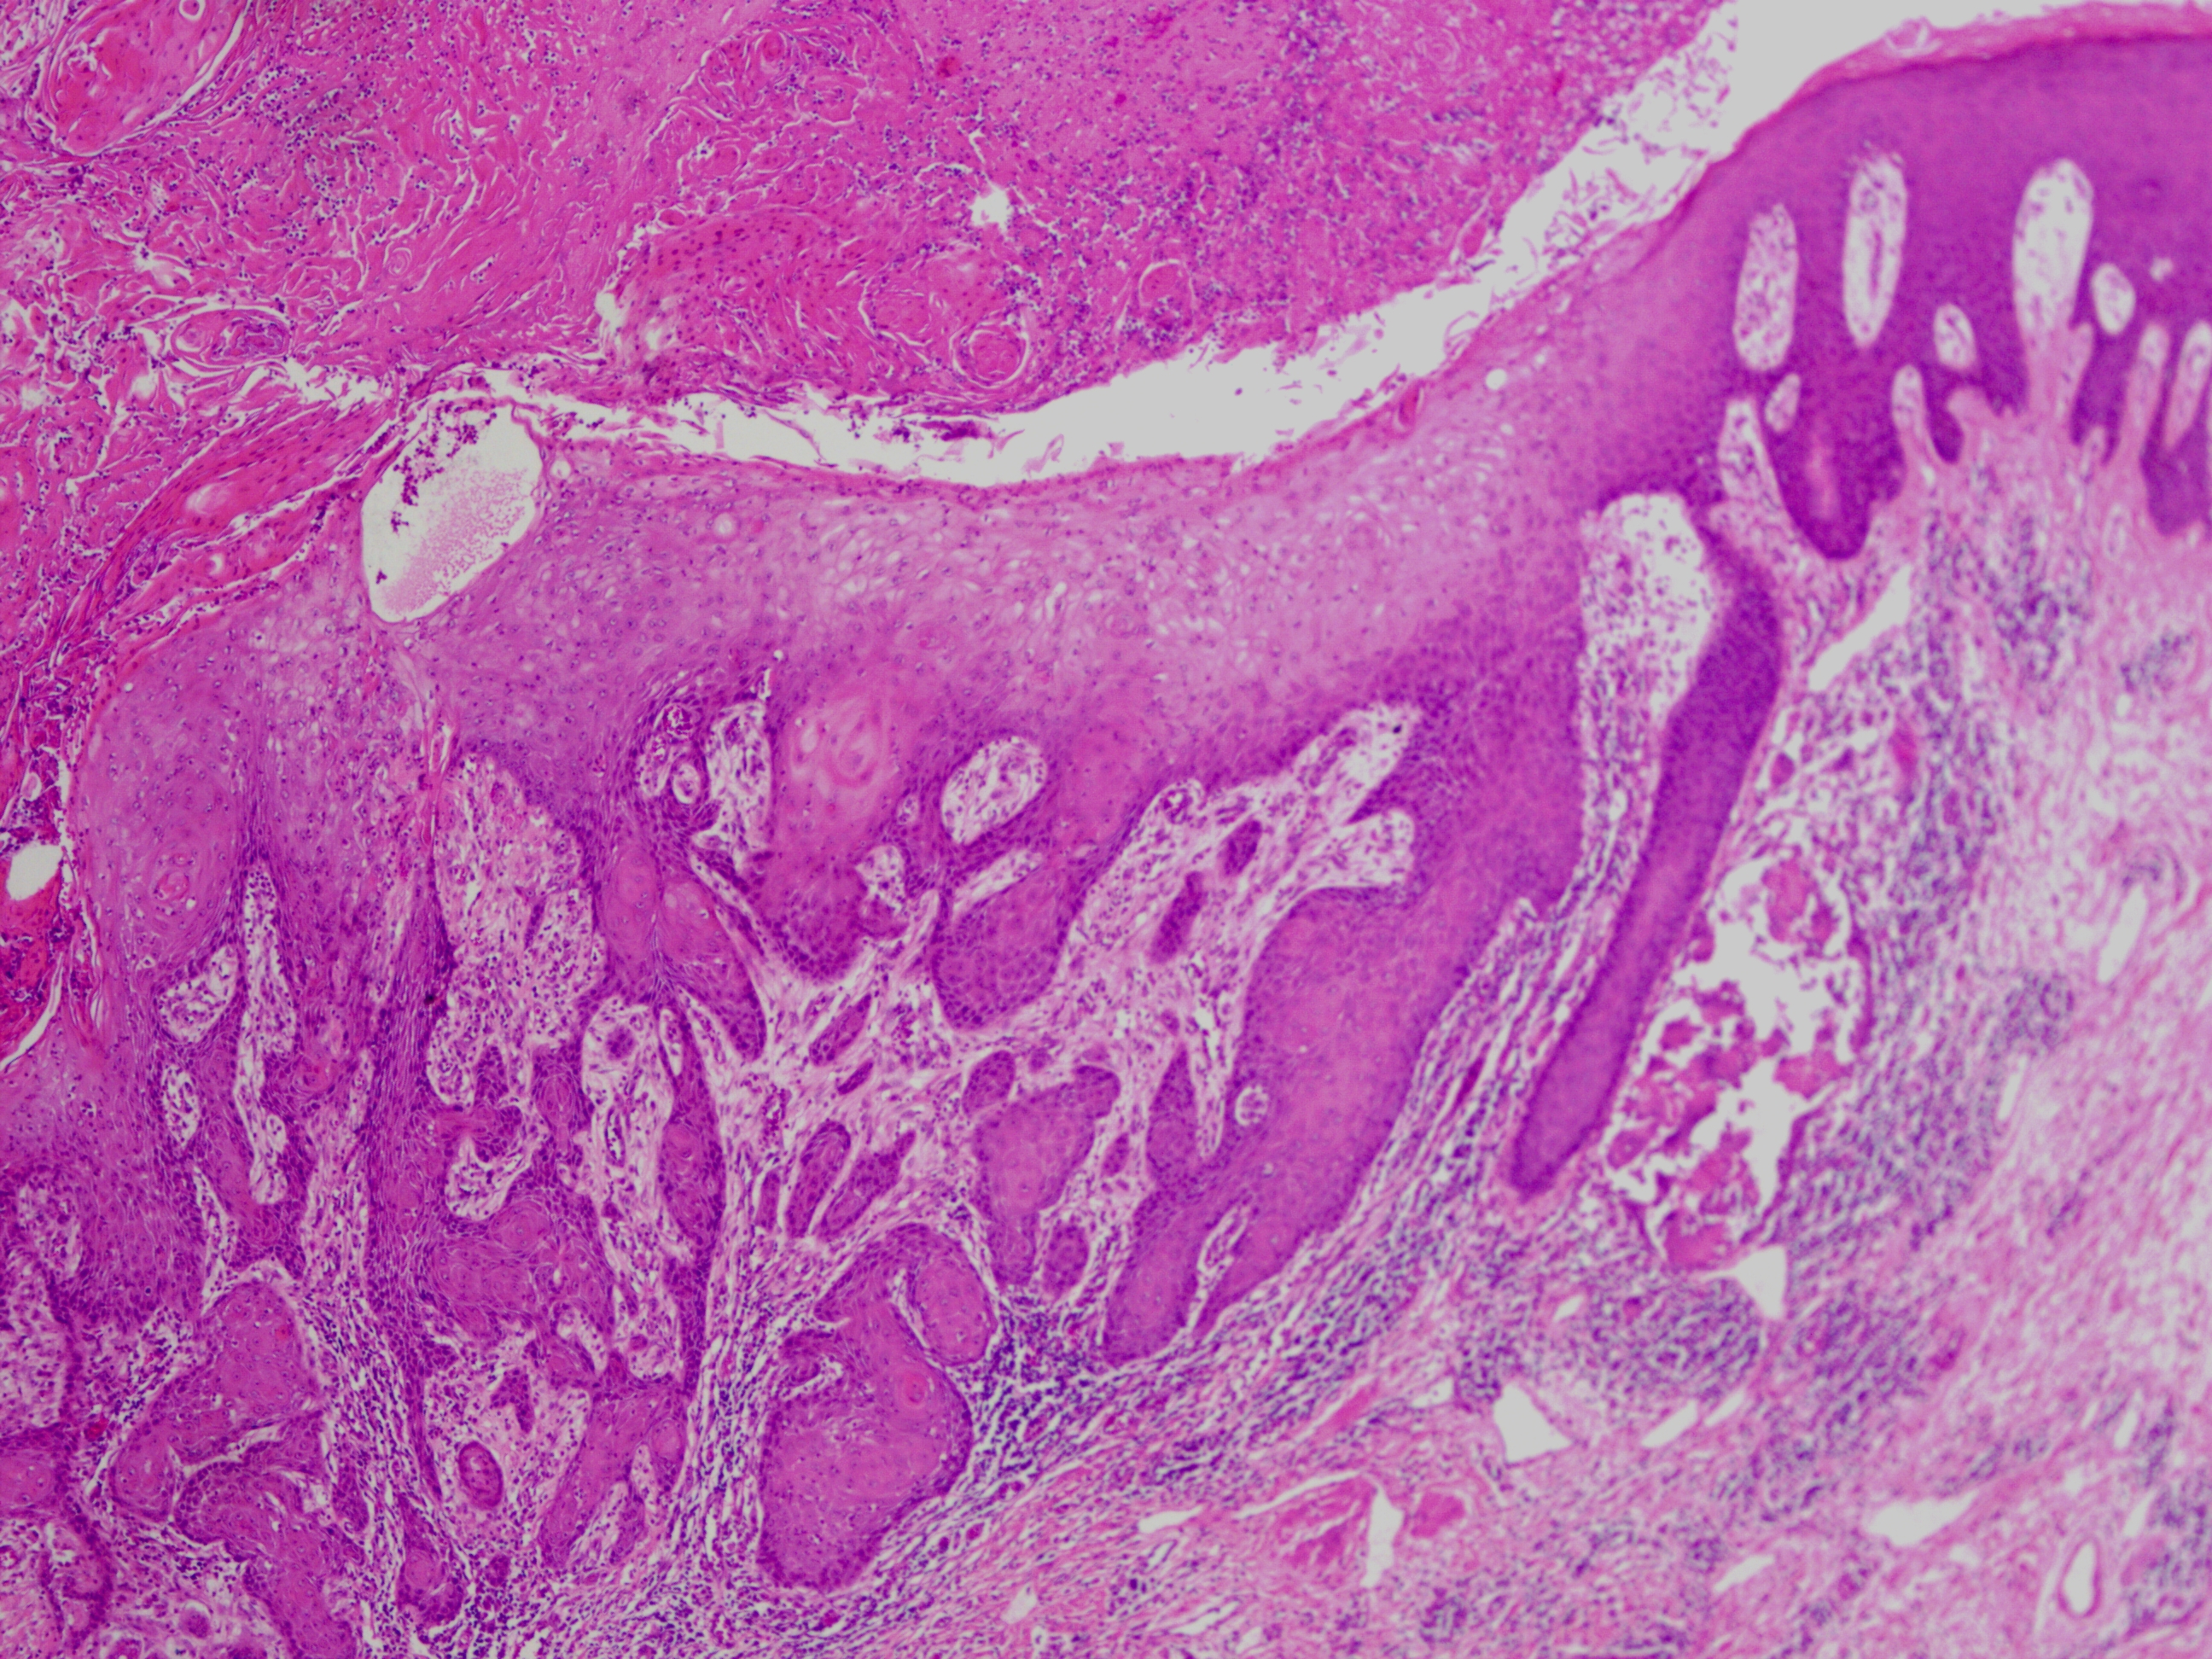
(H&E, ×40)
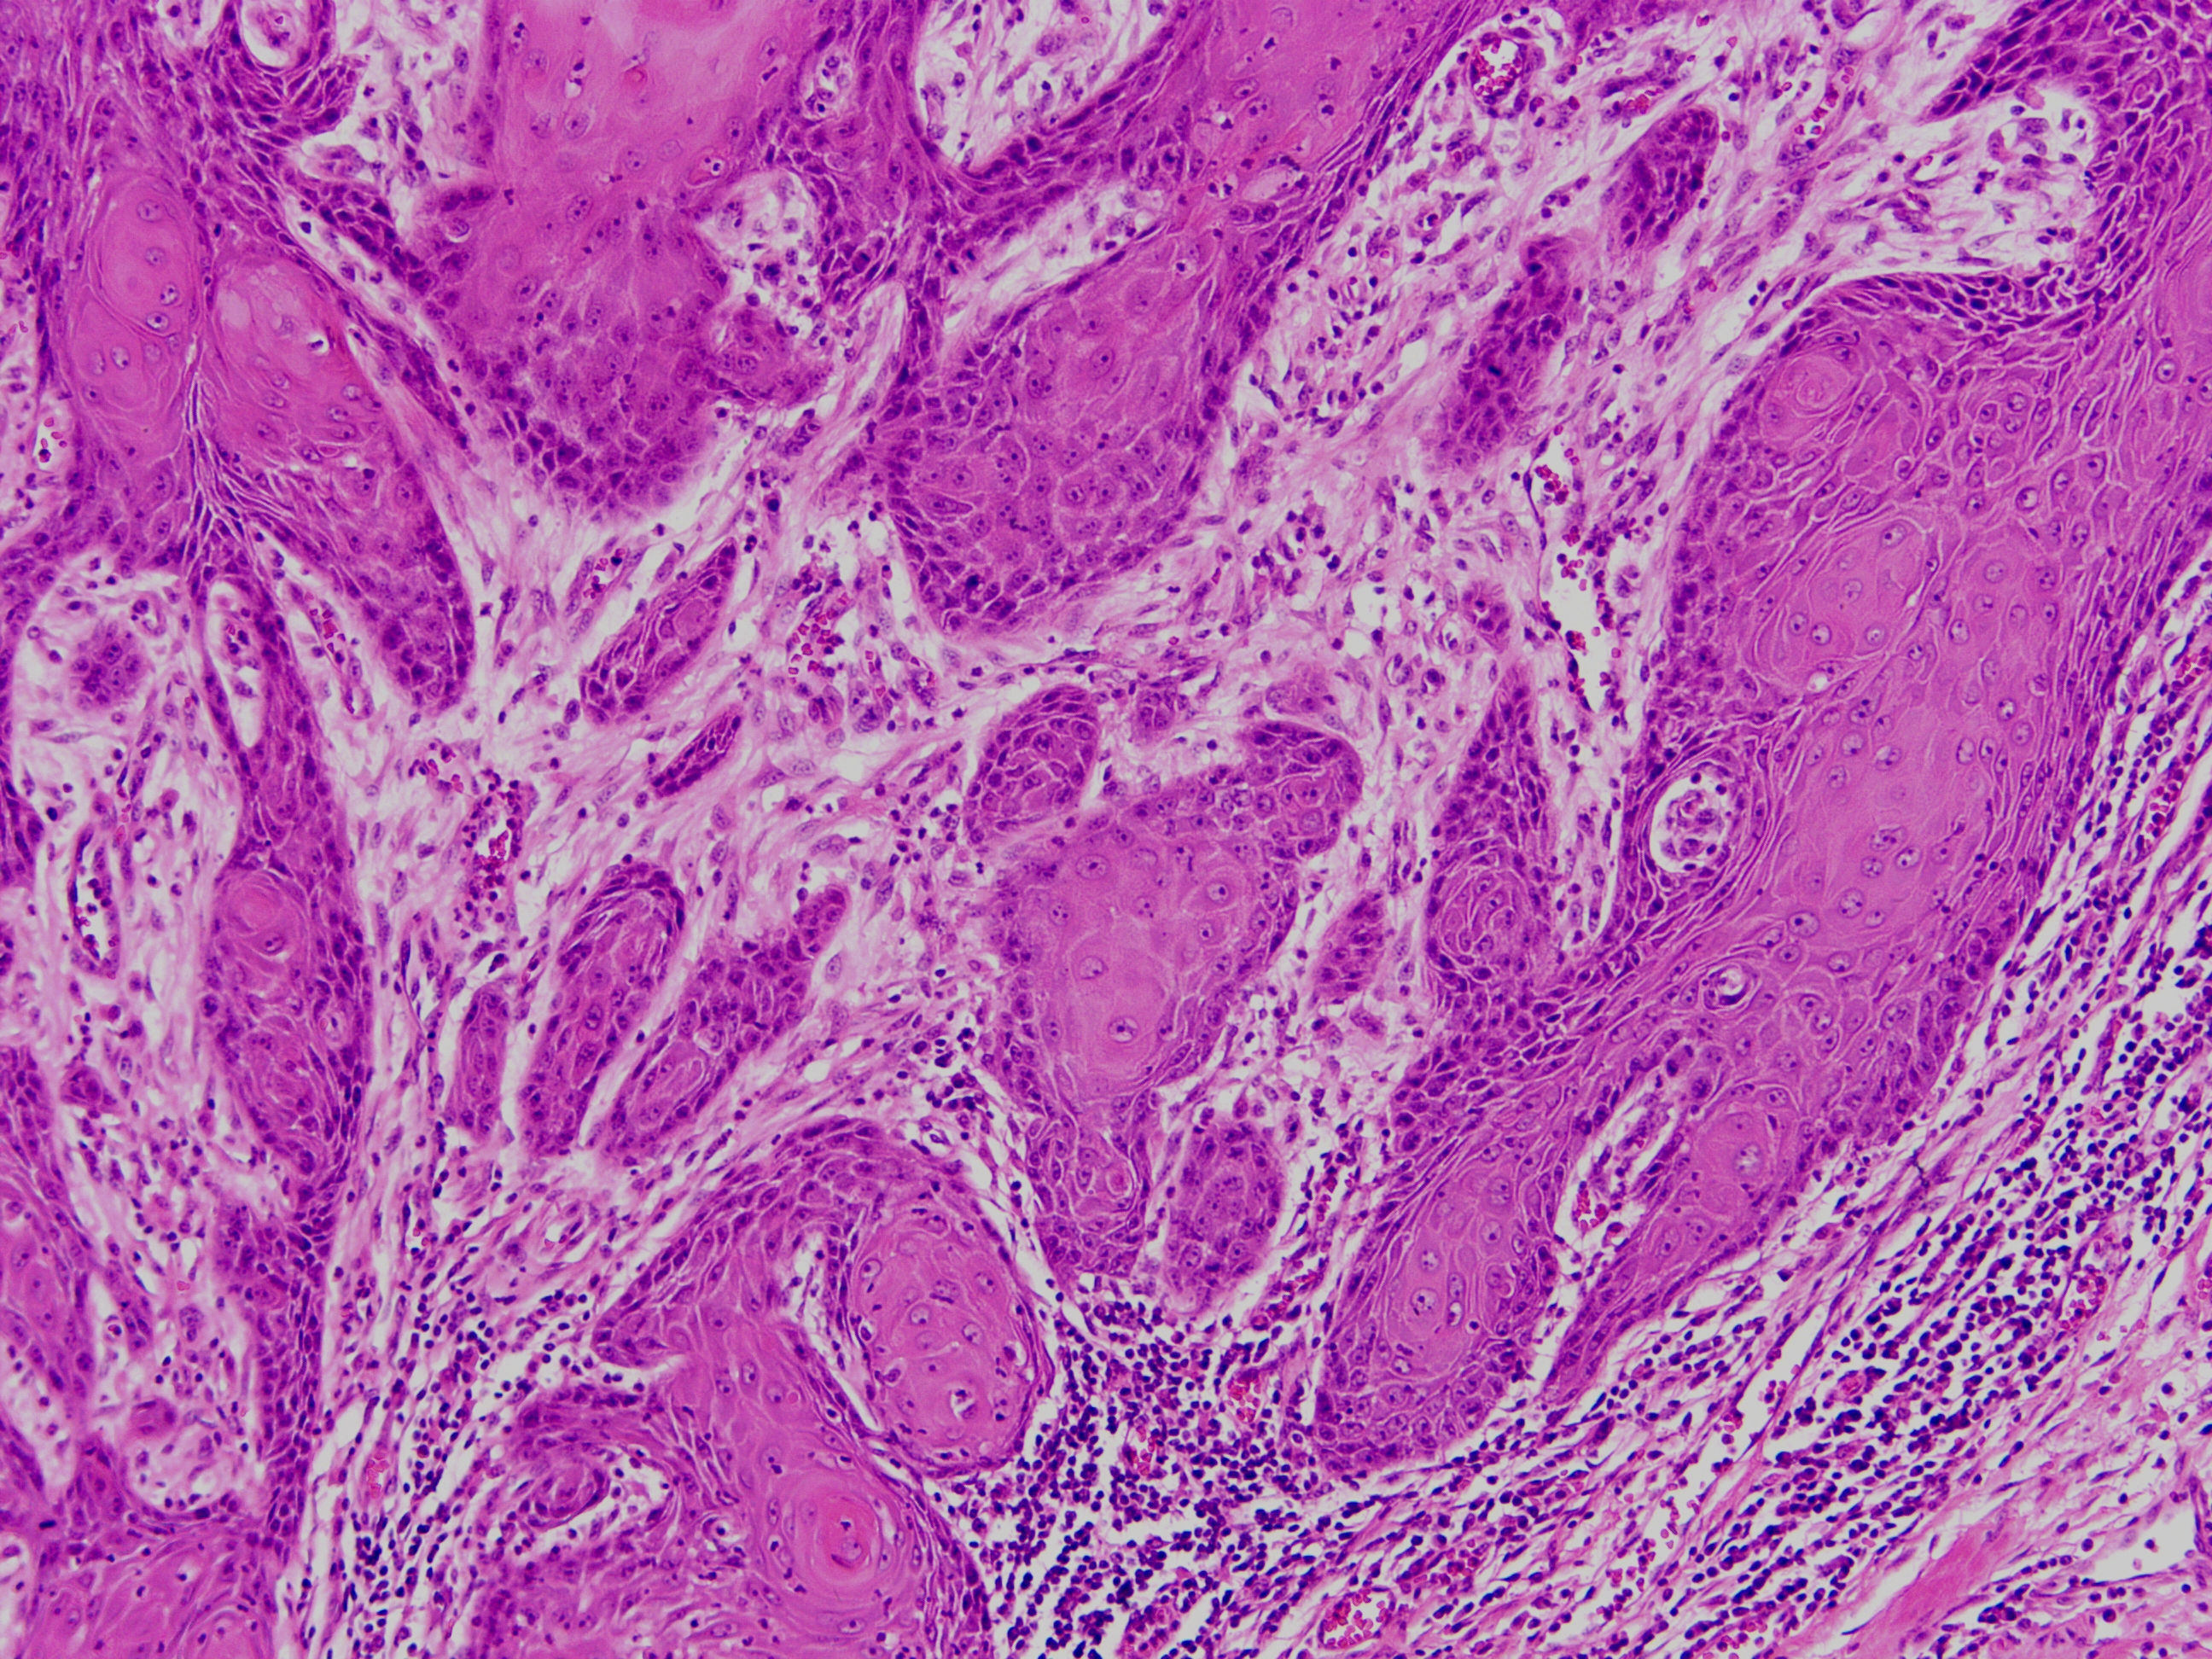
(H&E, ×100)
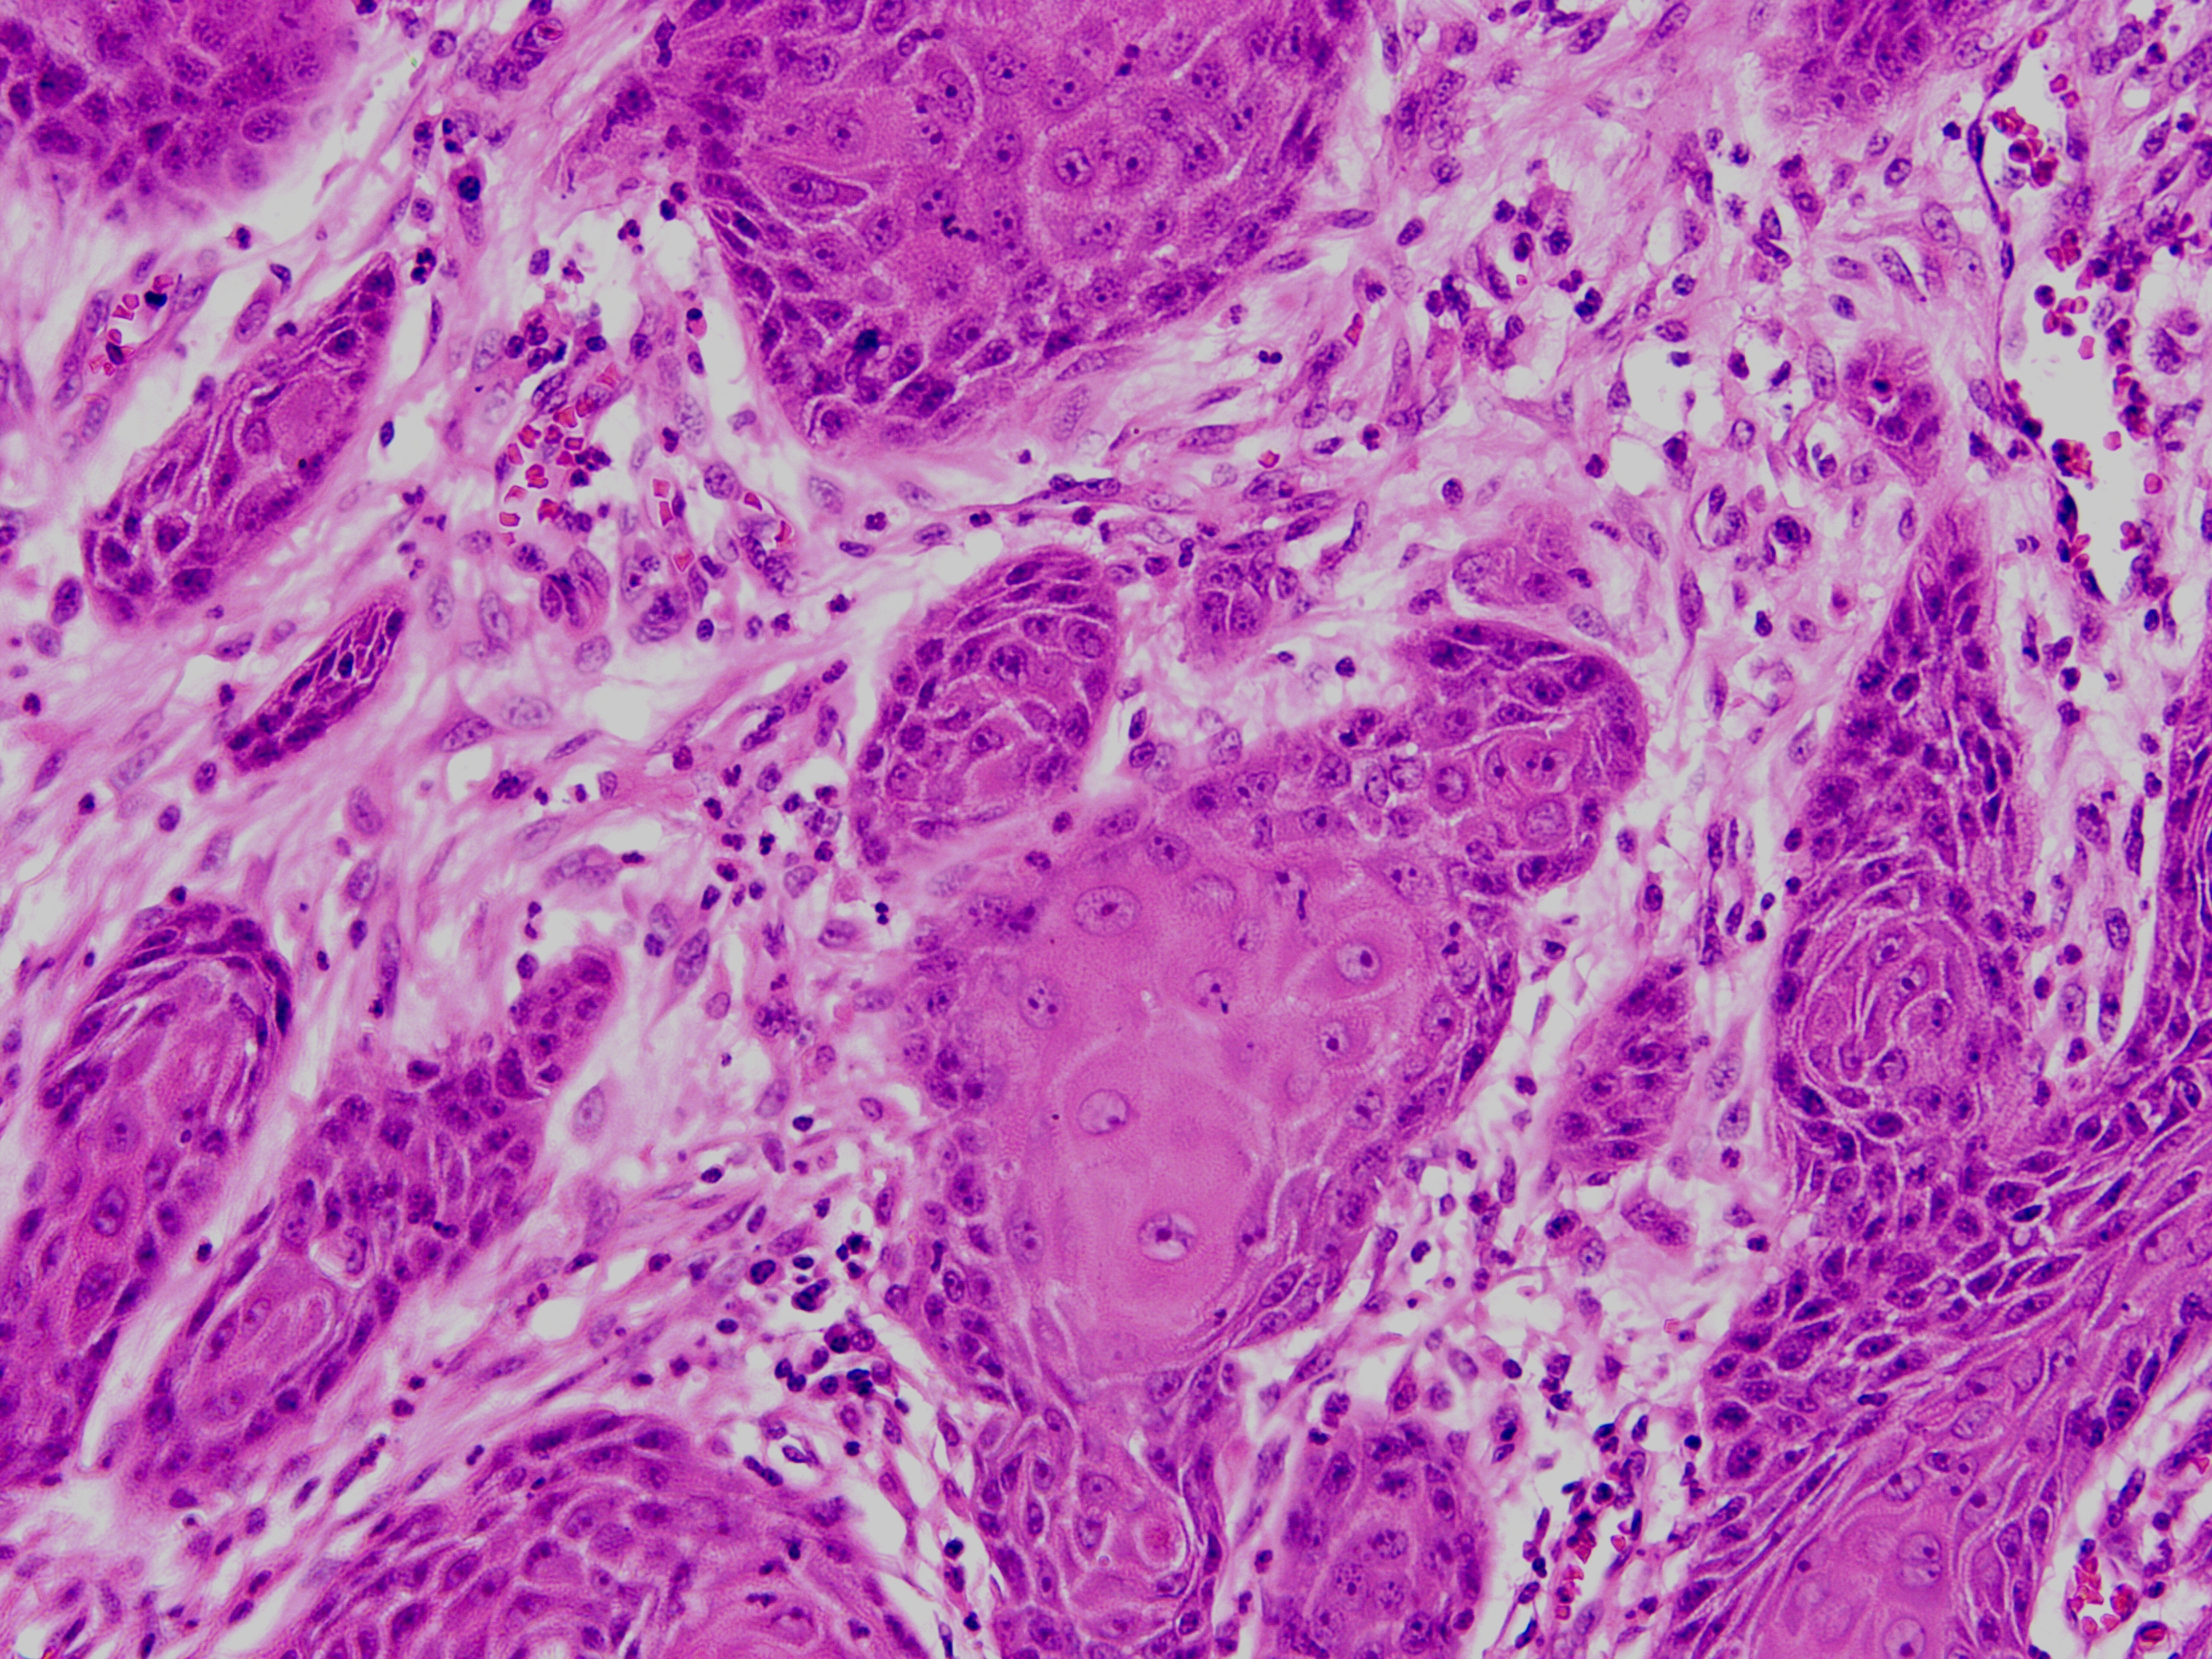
(H&E, ×200)
H&E section from the gingiva or jaw showing the tumor.
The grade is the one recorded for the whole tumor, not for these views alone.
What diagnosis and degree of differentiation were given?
Well differentiated oral squamous cell carcinoma.